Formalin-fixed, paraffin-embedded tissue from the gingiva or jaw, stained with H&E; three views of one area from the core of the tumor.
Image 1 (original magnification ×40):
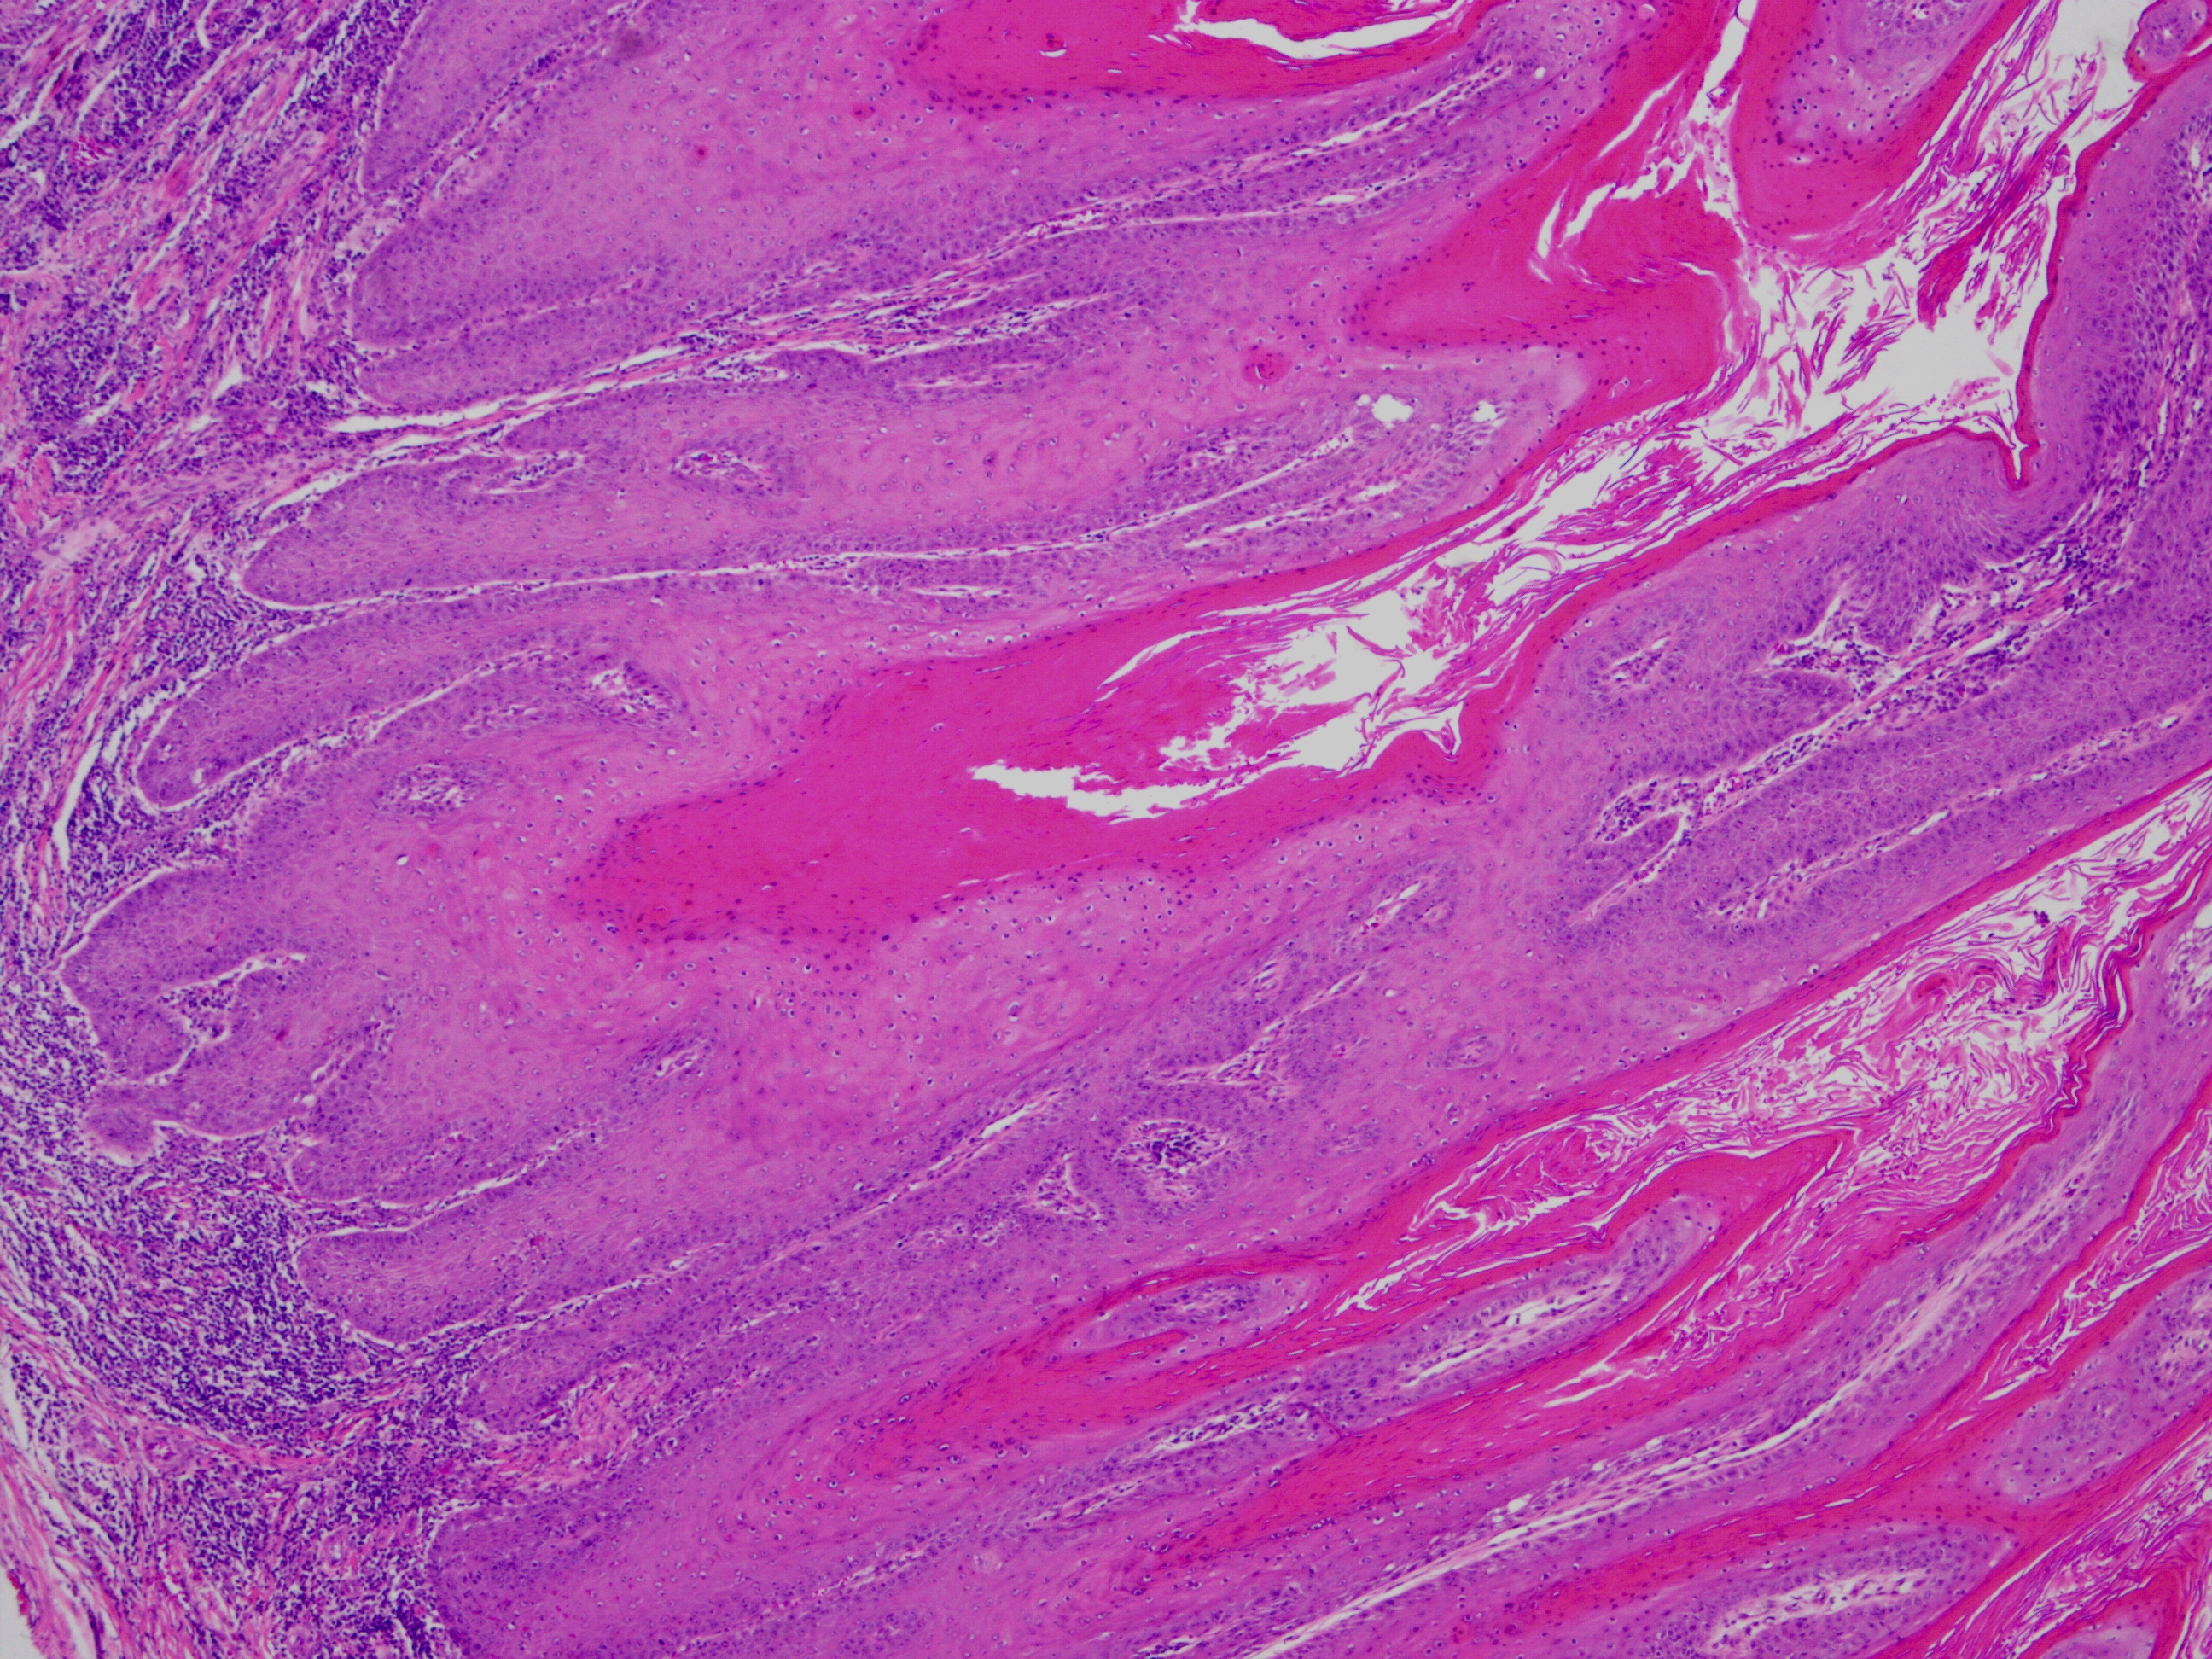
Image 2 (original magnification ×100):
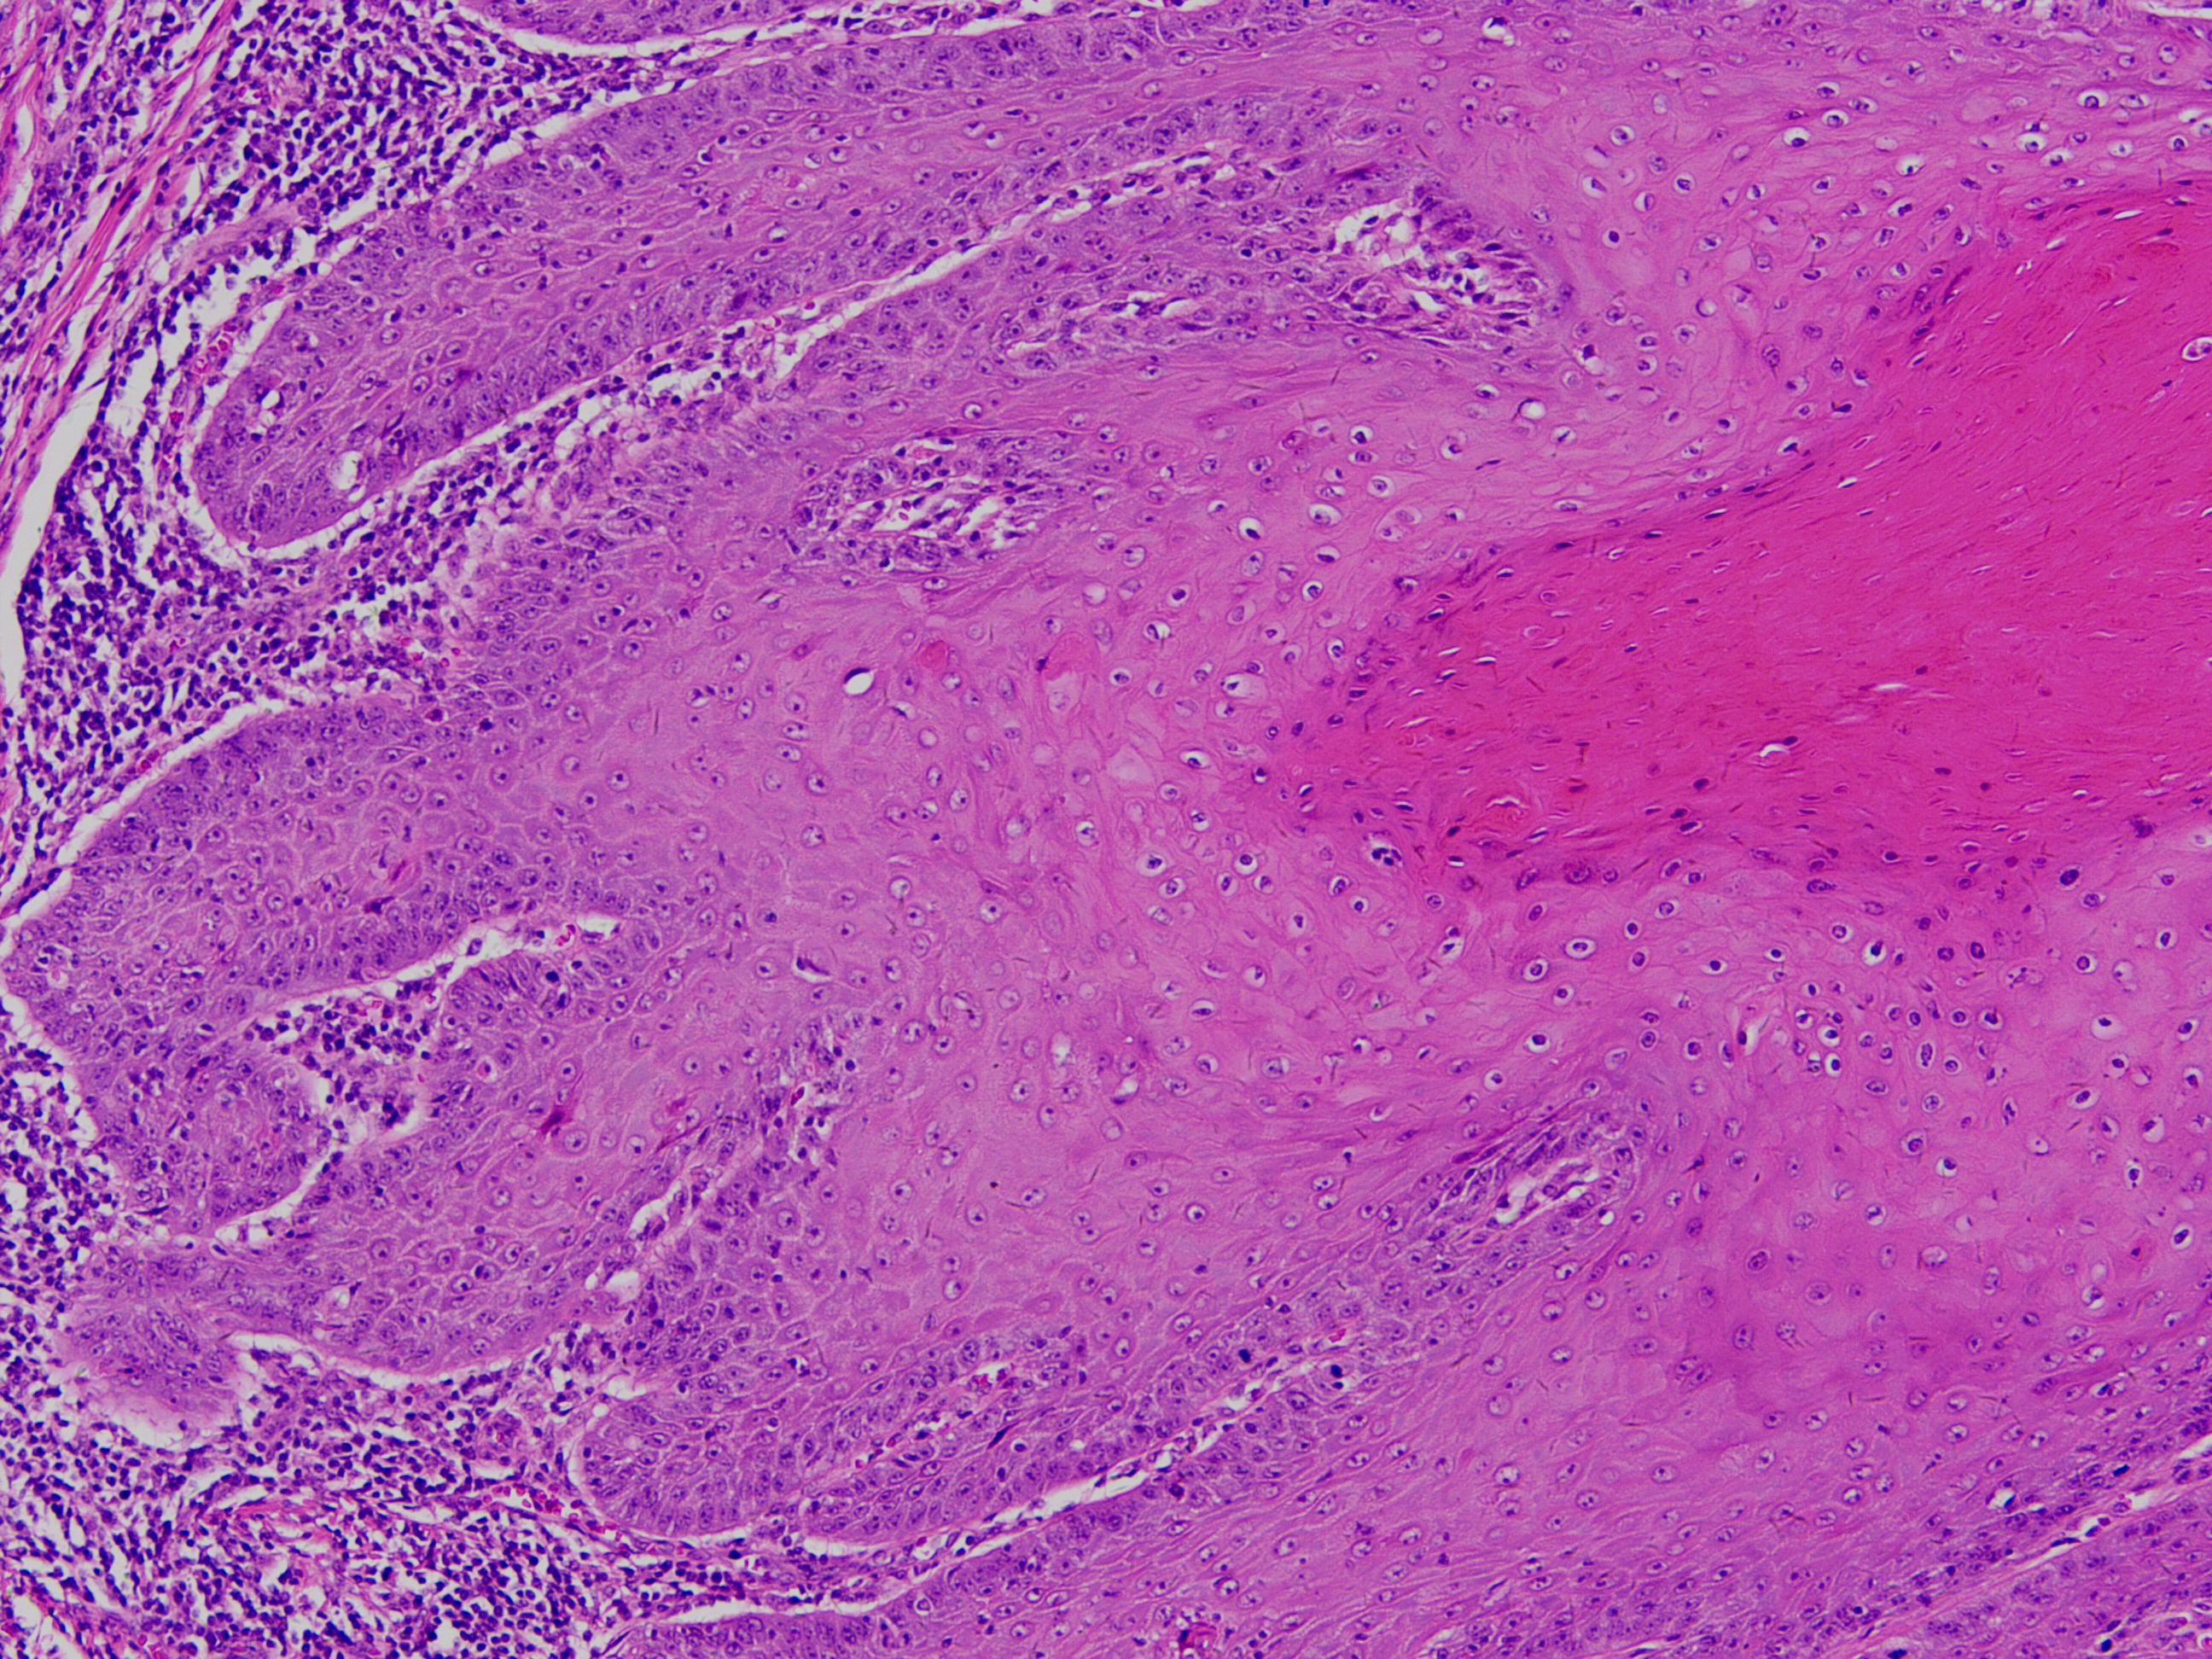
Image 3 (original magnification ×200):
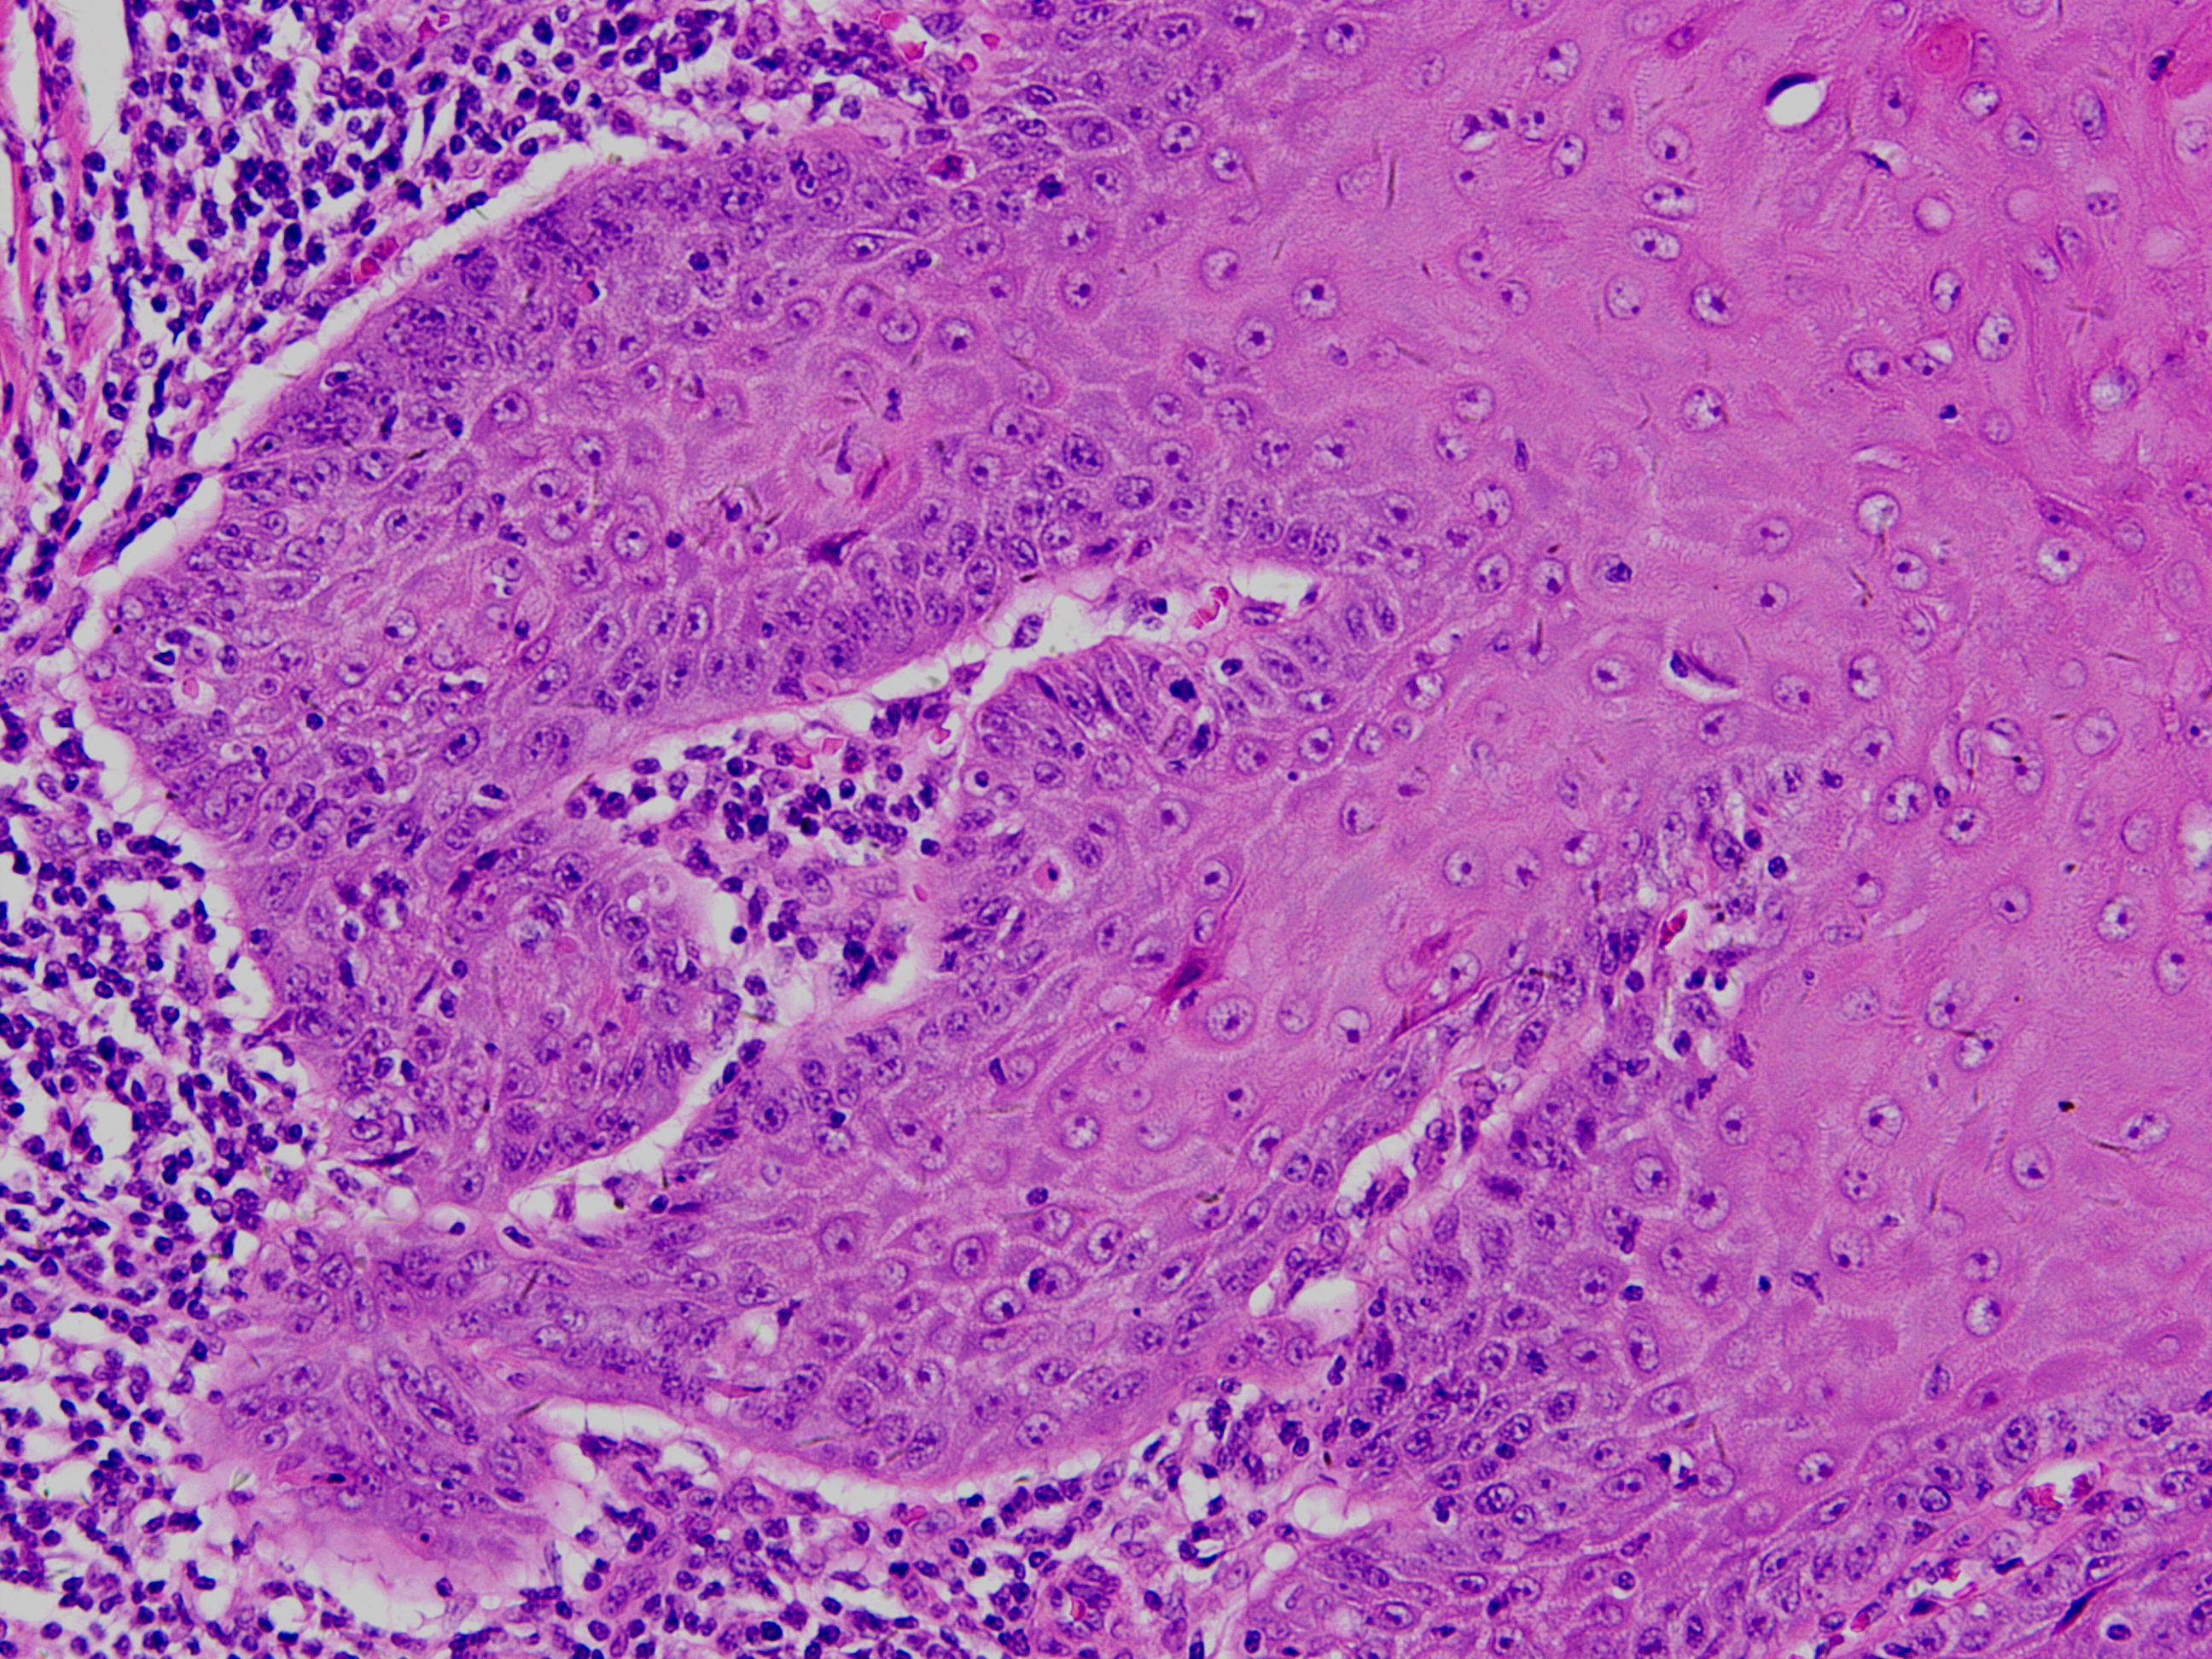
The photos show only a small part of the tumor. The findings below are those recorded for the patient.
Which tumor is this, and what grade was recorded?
Well differentiated oral squamous cell carcinoma.
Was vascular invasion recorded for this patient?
No.
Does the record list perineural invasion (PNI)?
No, none was recorded.
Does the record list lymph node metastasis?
No, none was recorded.
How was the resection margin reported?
Negative.